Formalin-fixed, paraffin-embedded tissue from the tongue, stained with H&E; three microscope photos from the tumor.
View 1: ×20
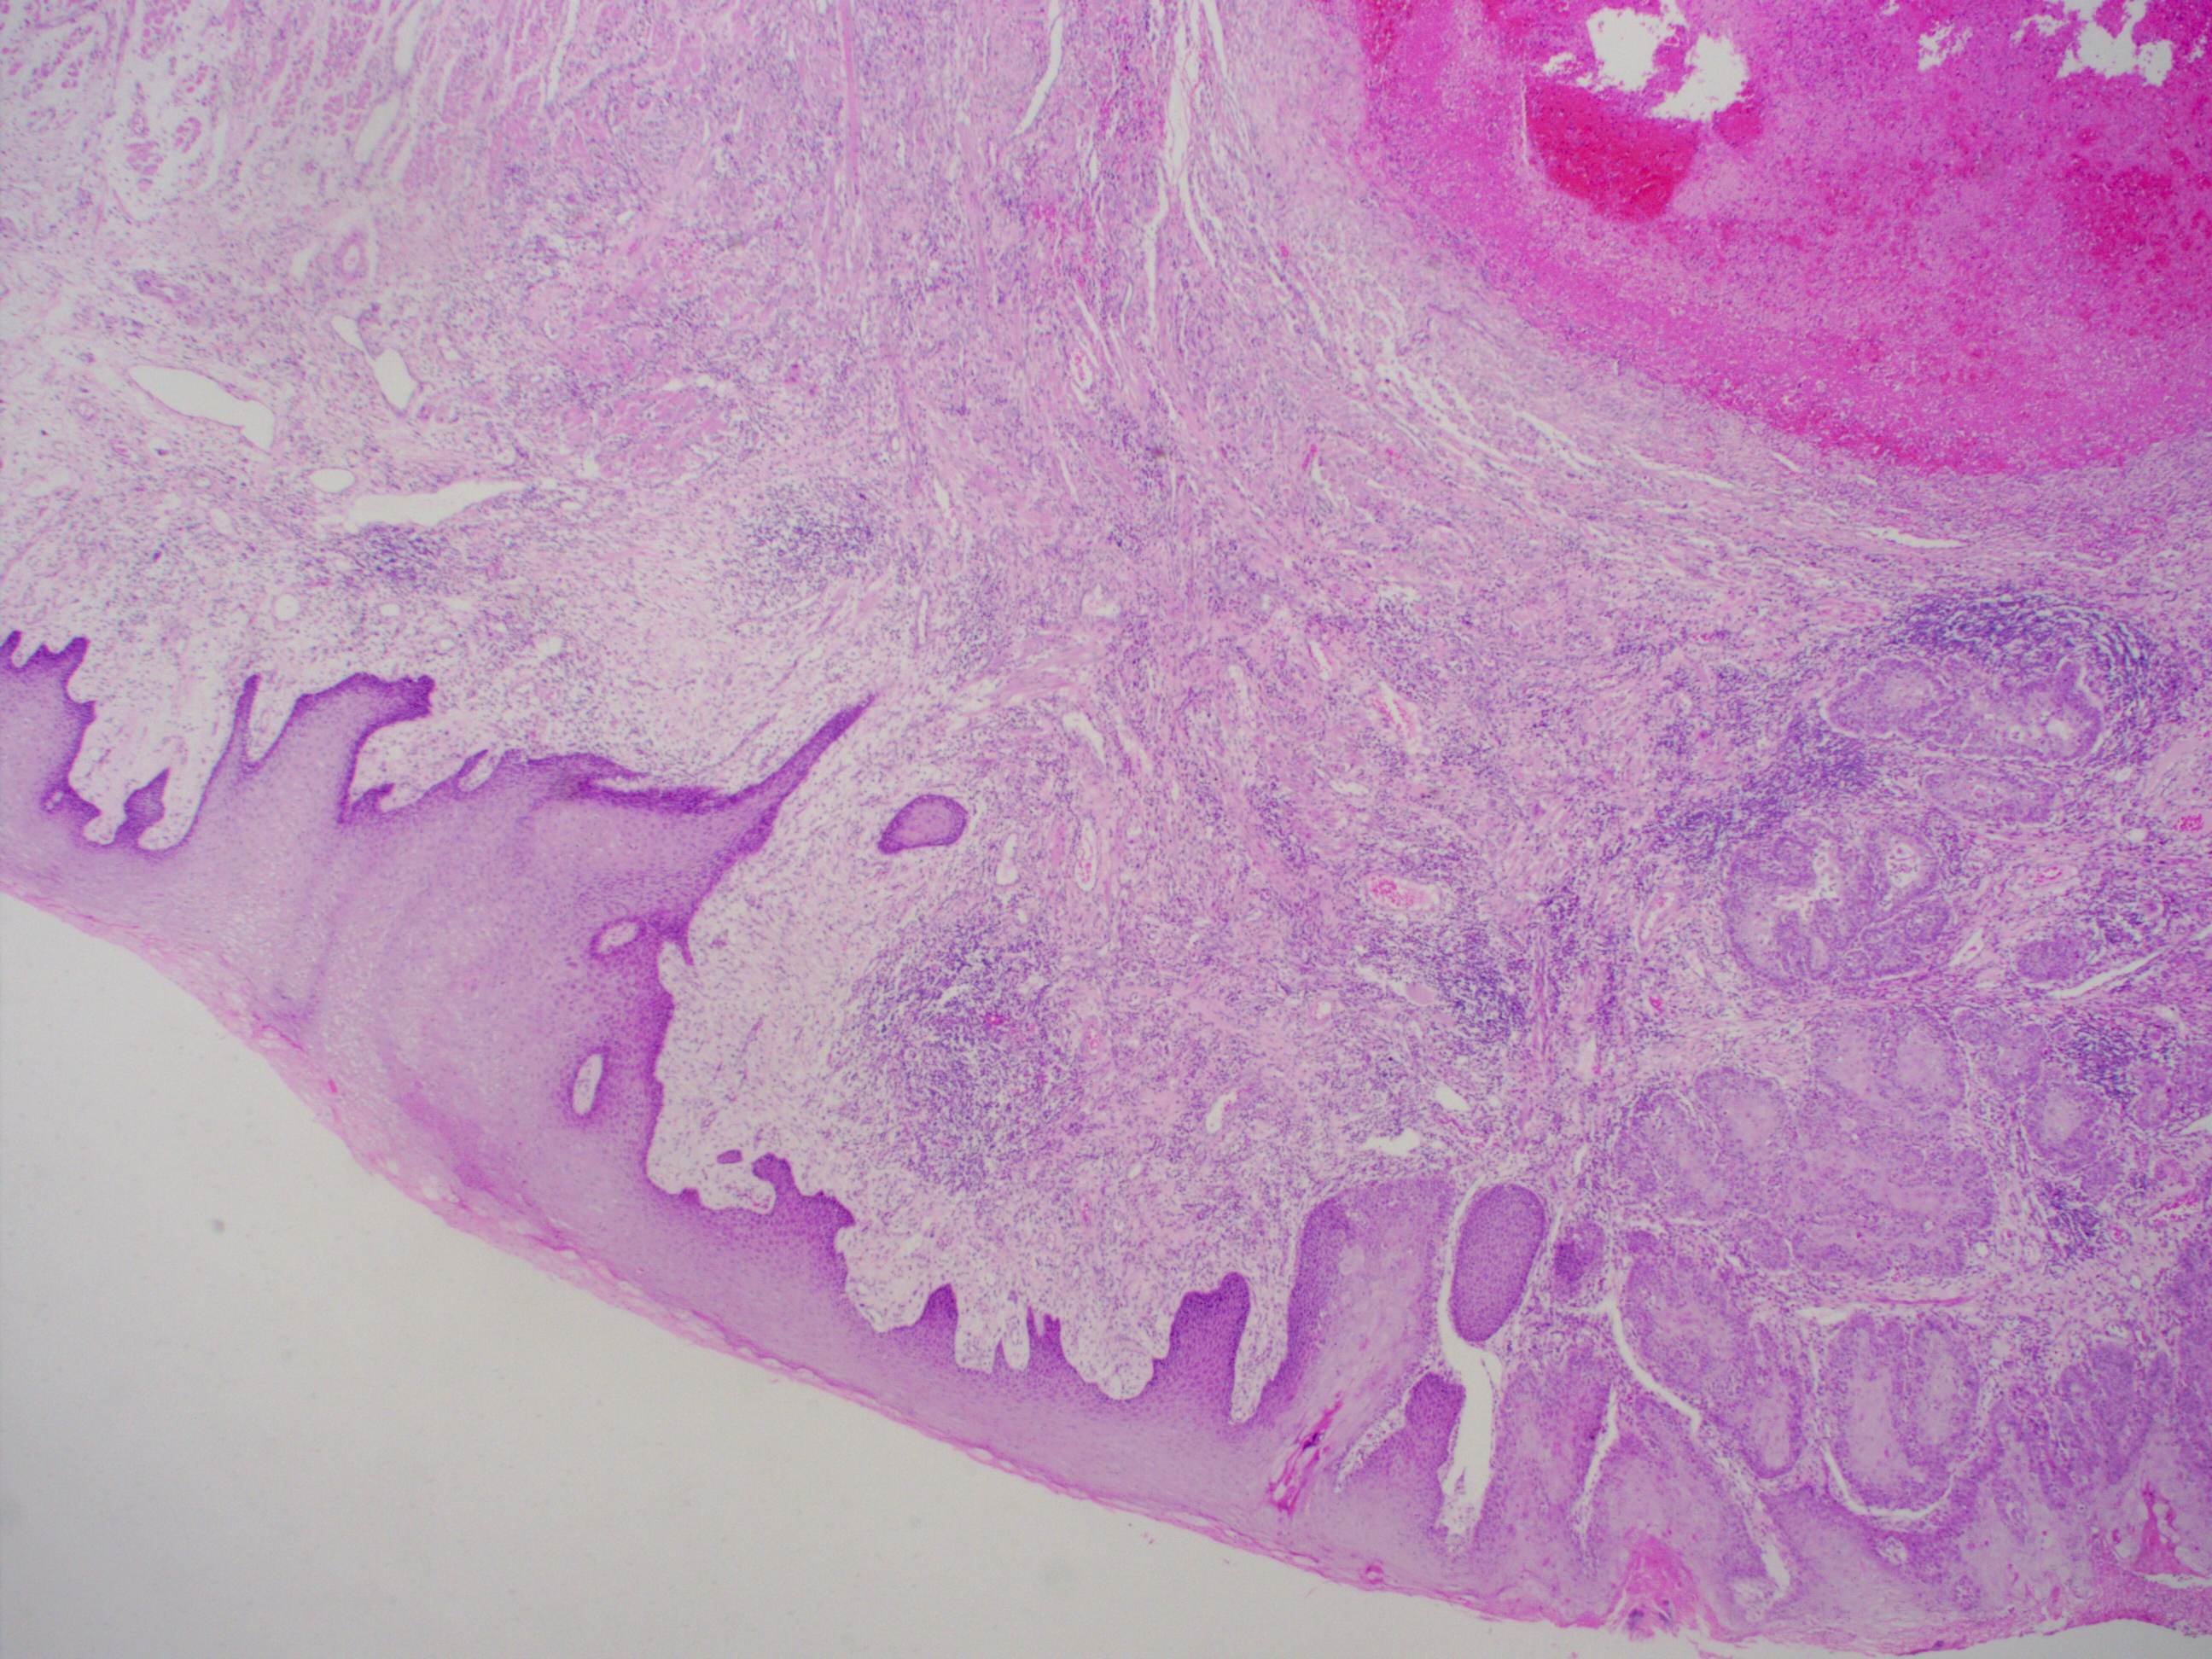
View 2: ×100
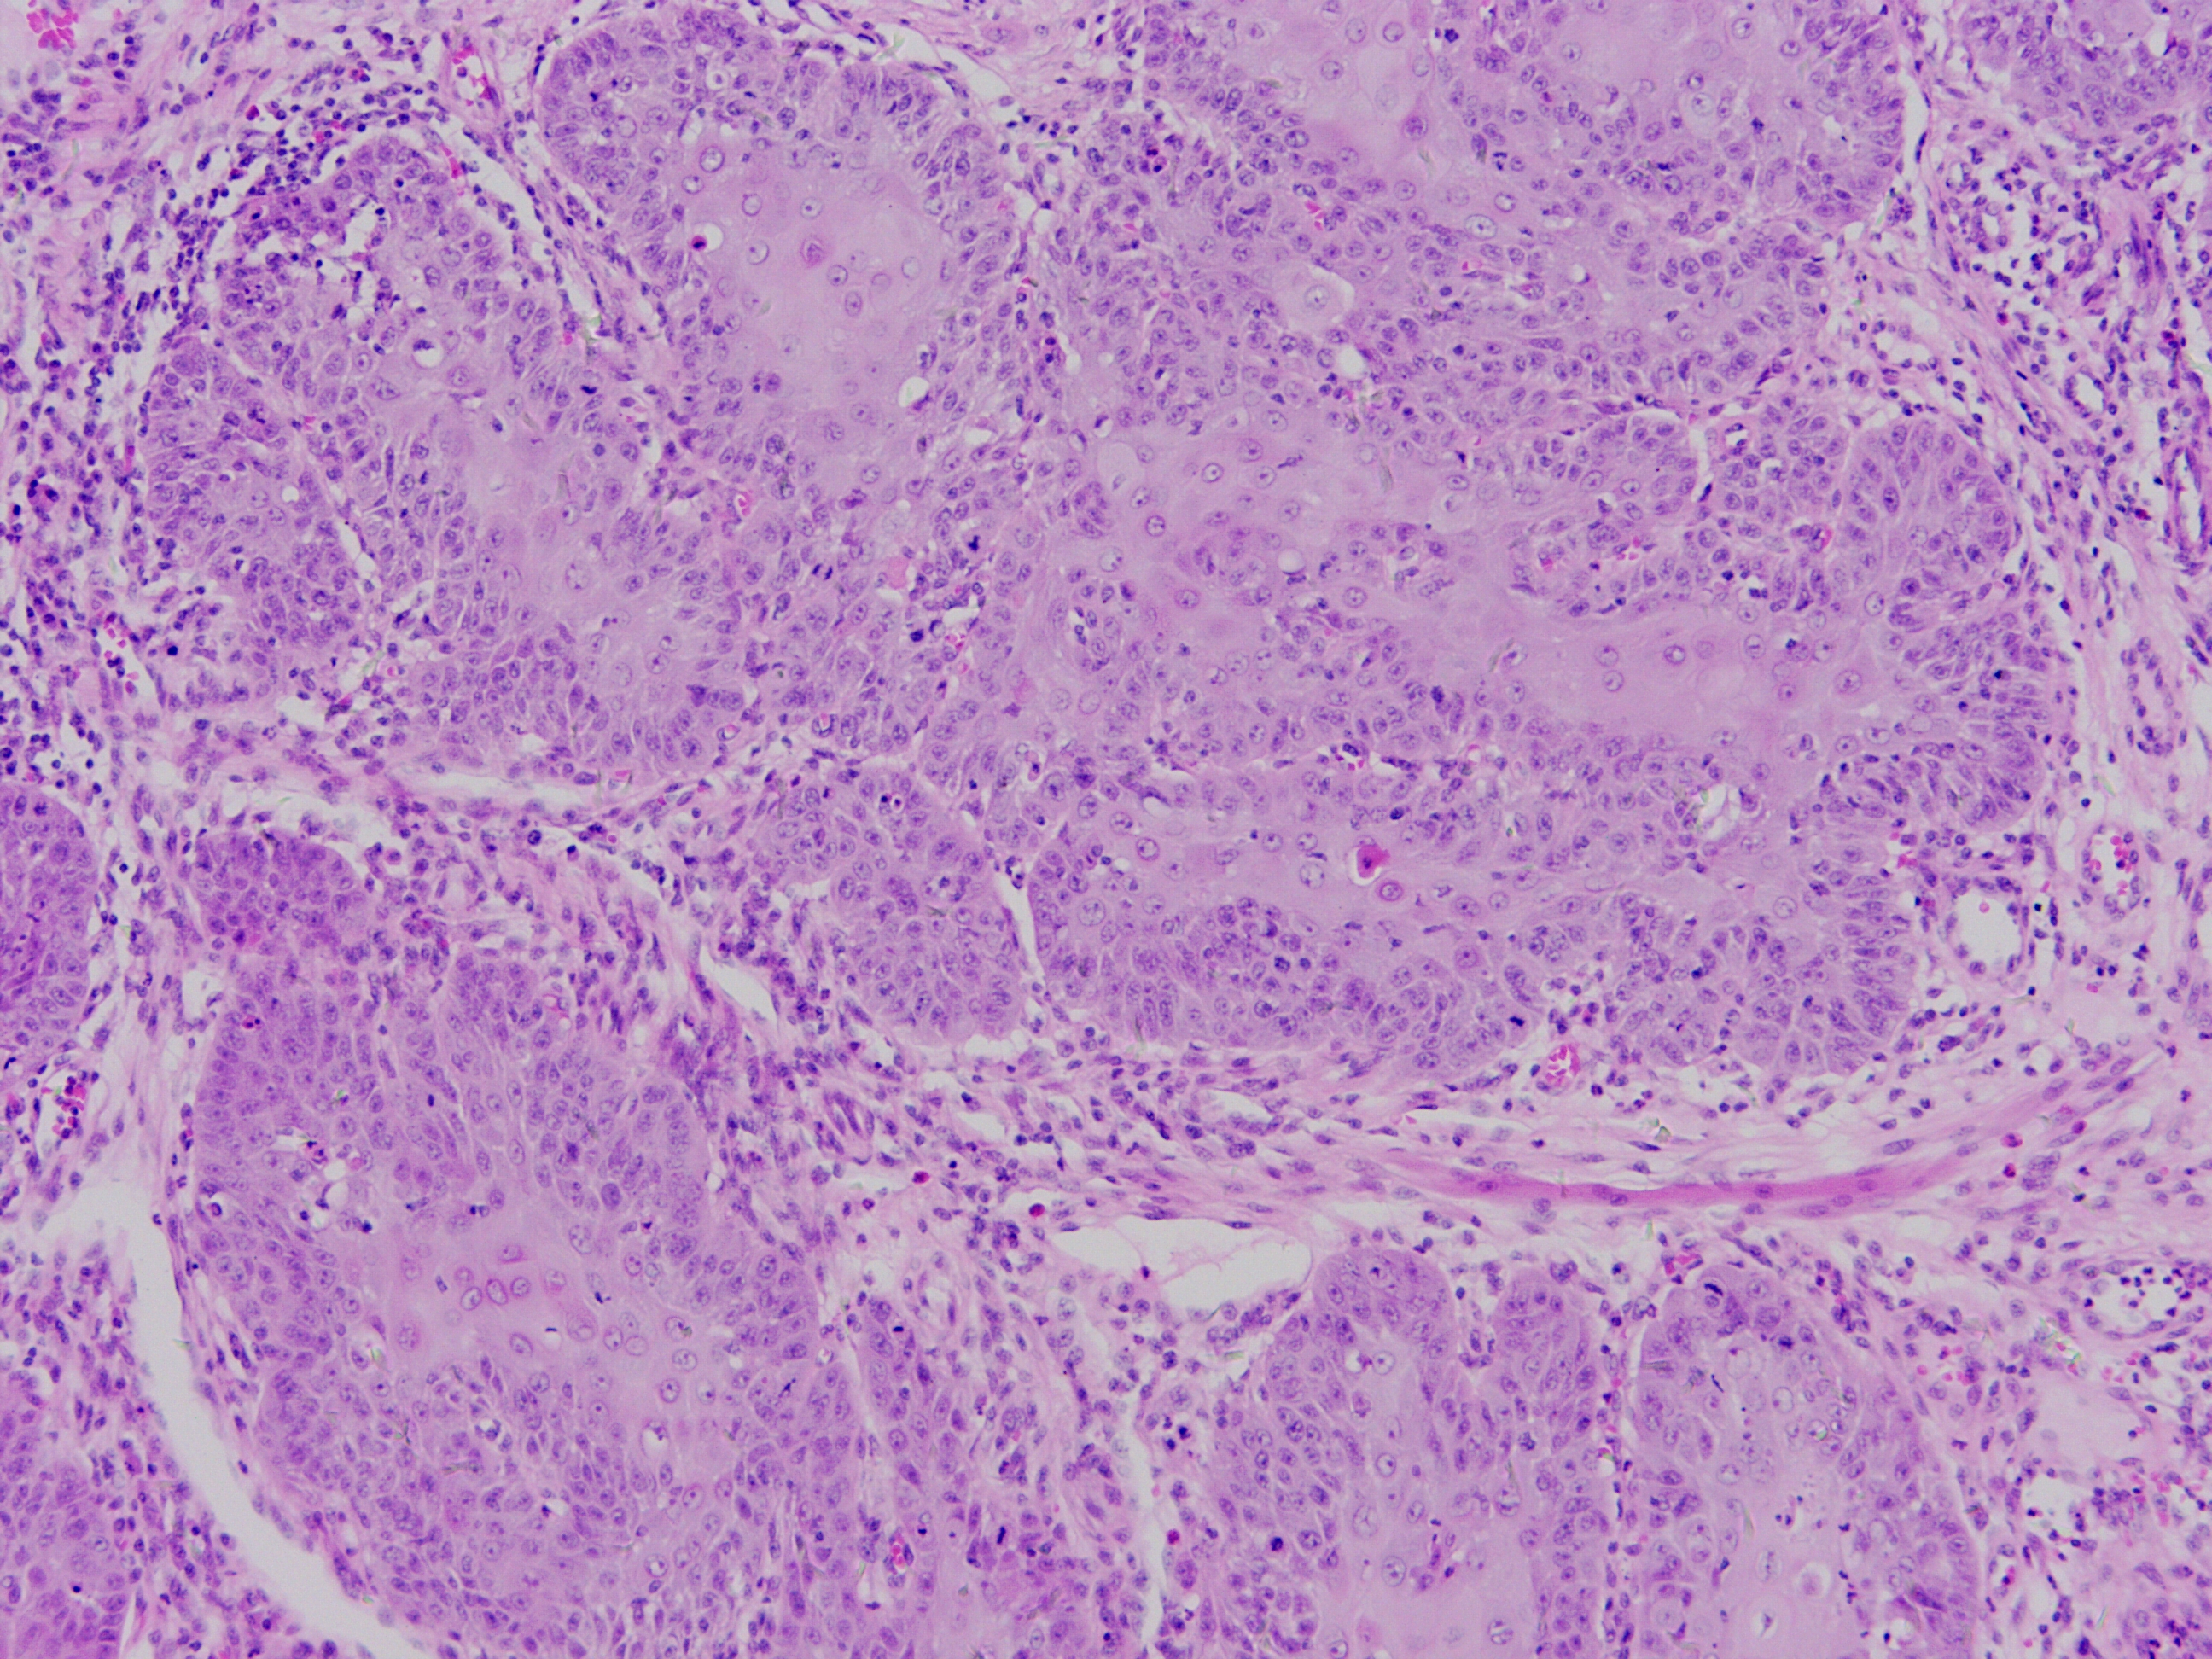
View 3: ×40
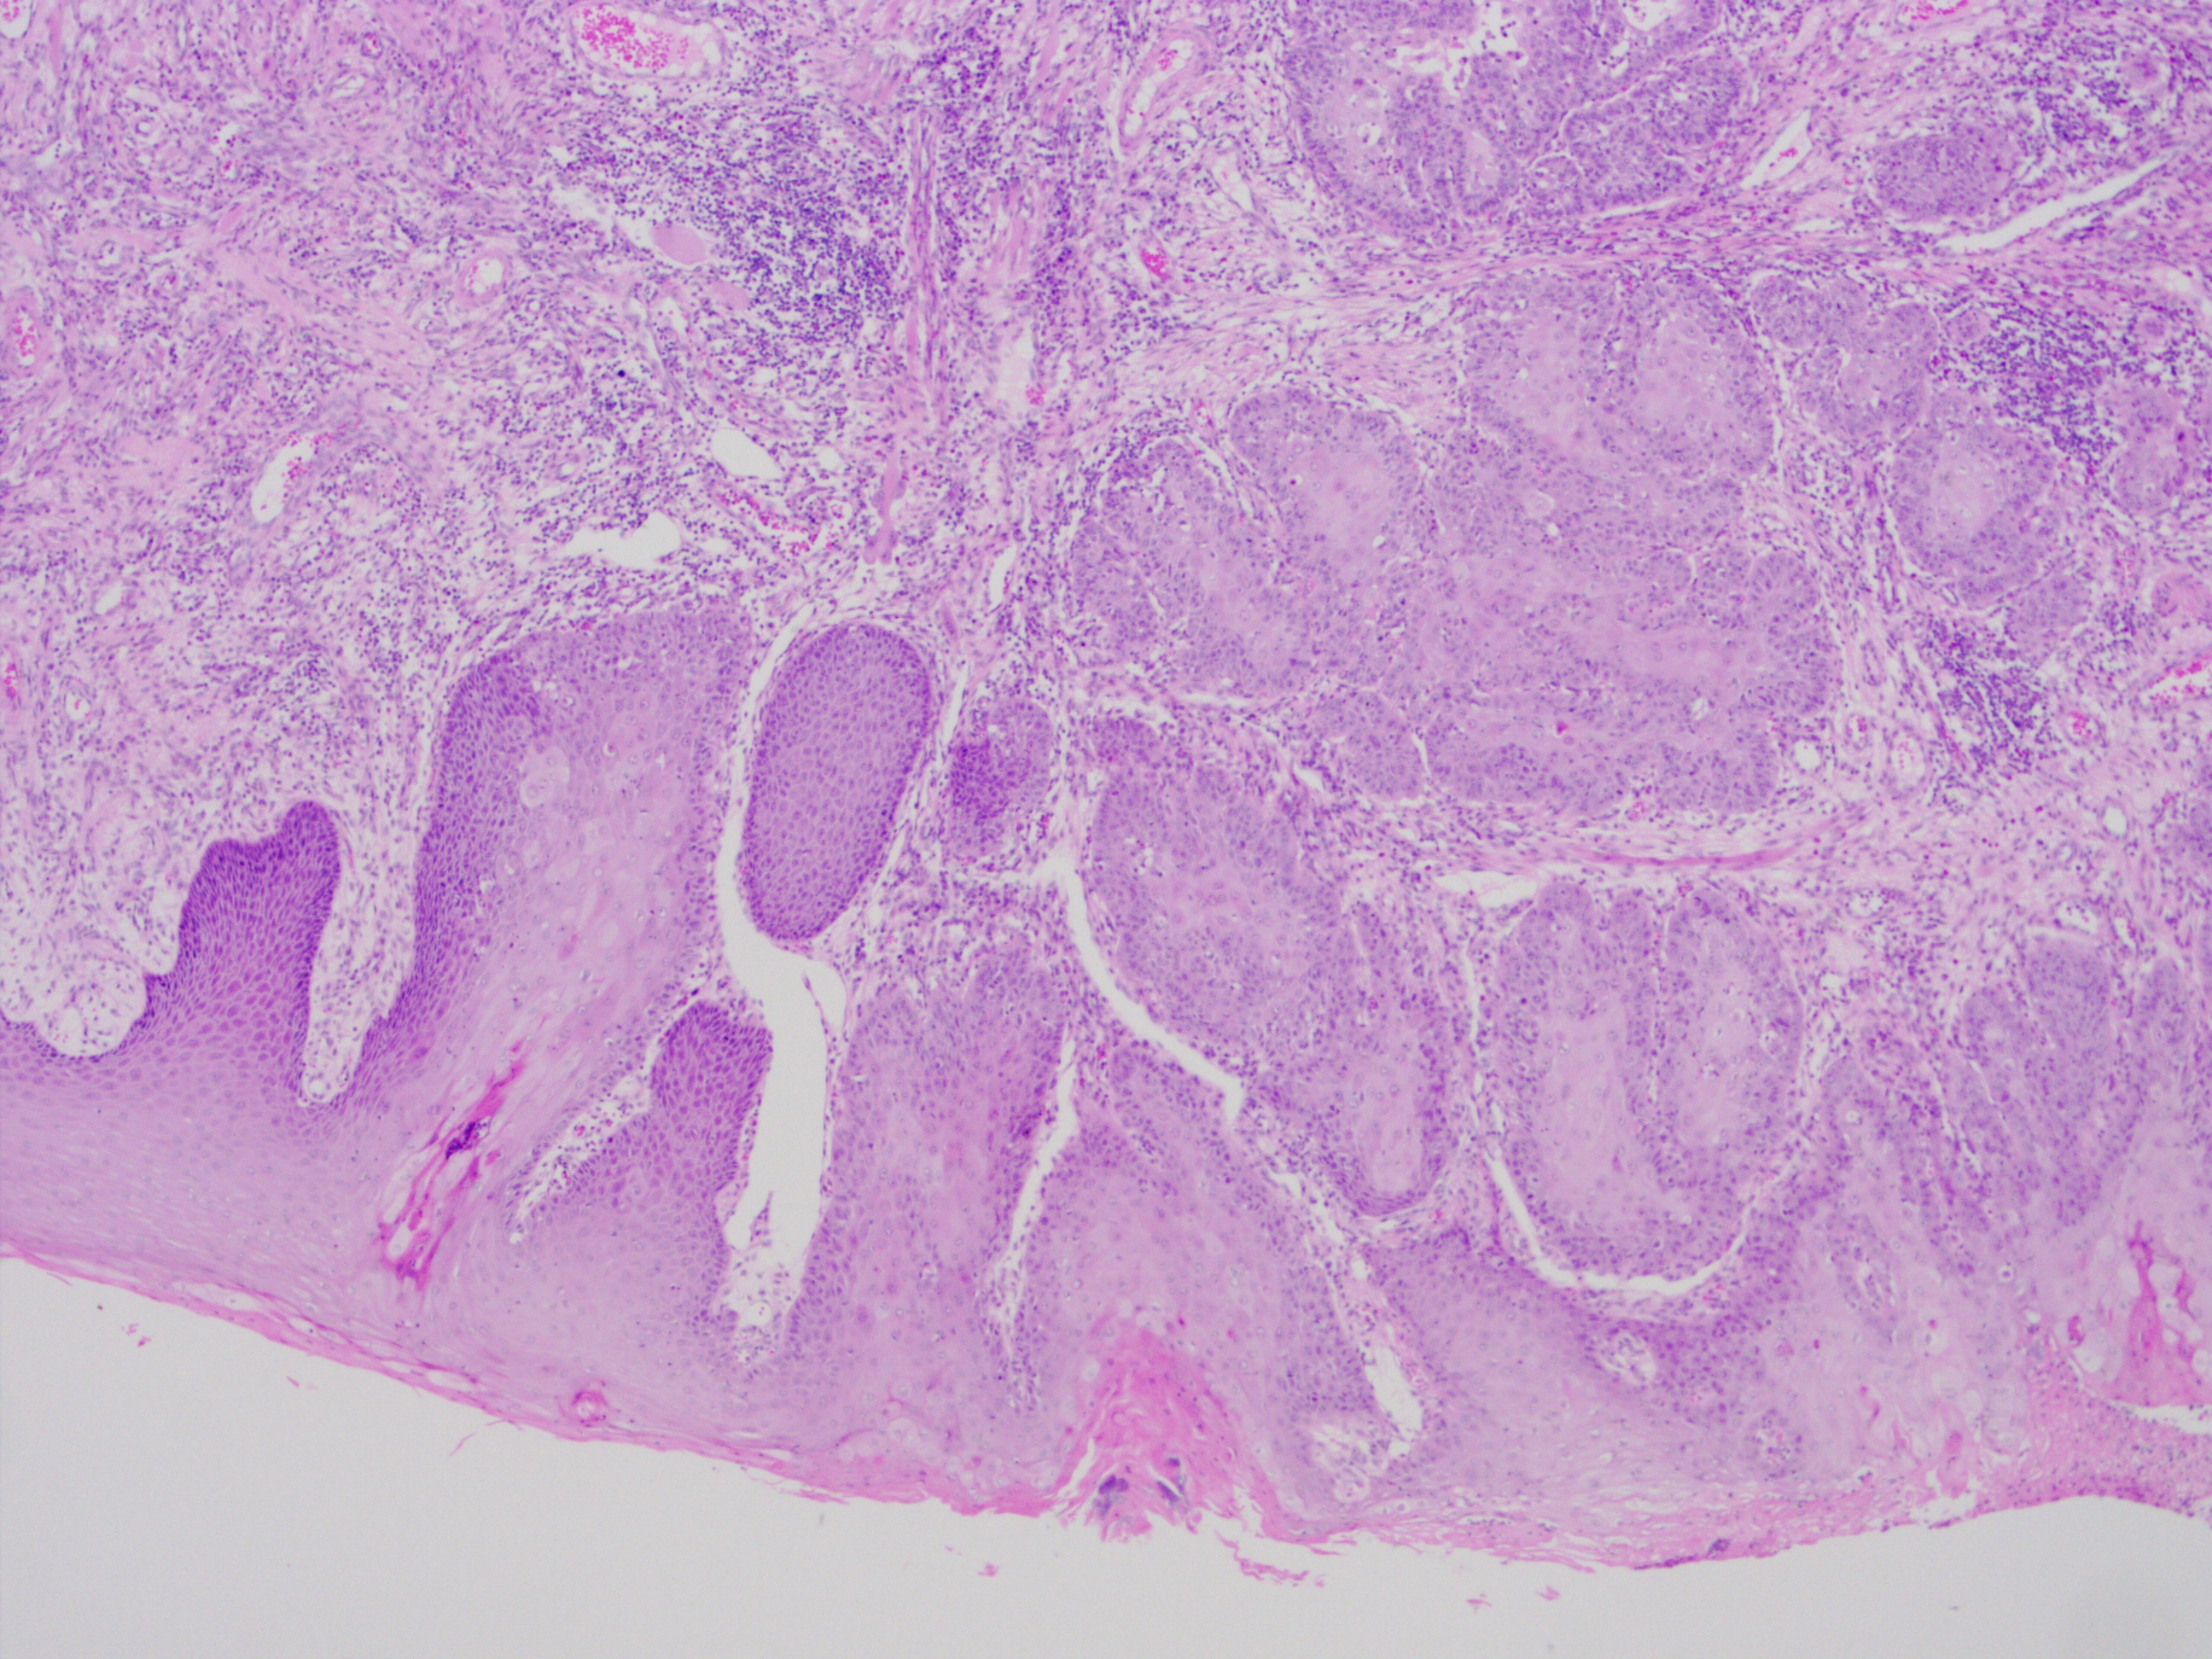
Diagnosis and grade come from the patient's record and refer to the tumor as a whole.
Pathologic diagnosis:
Well differentiated squamous cell carcinoma of the tongue.